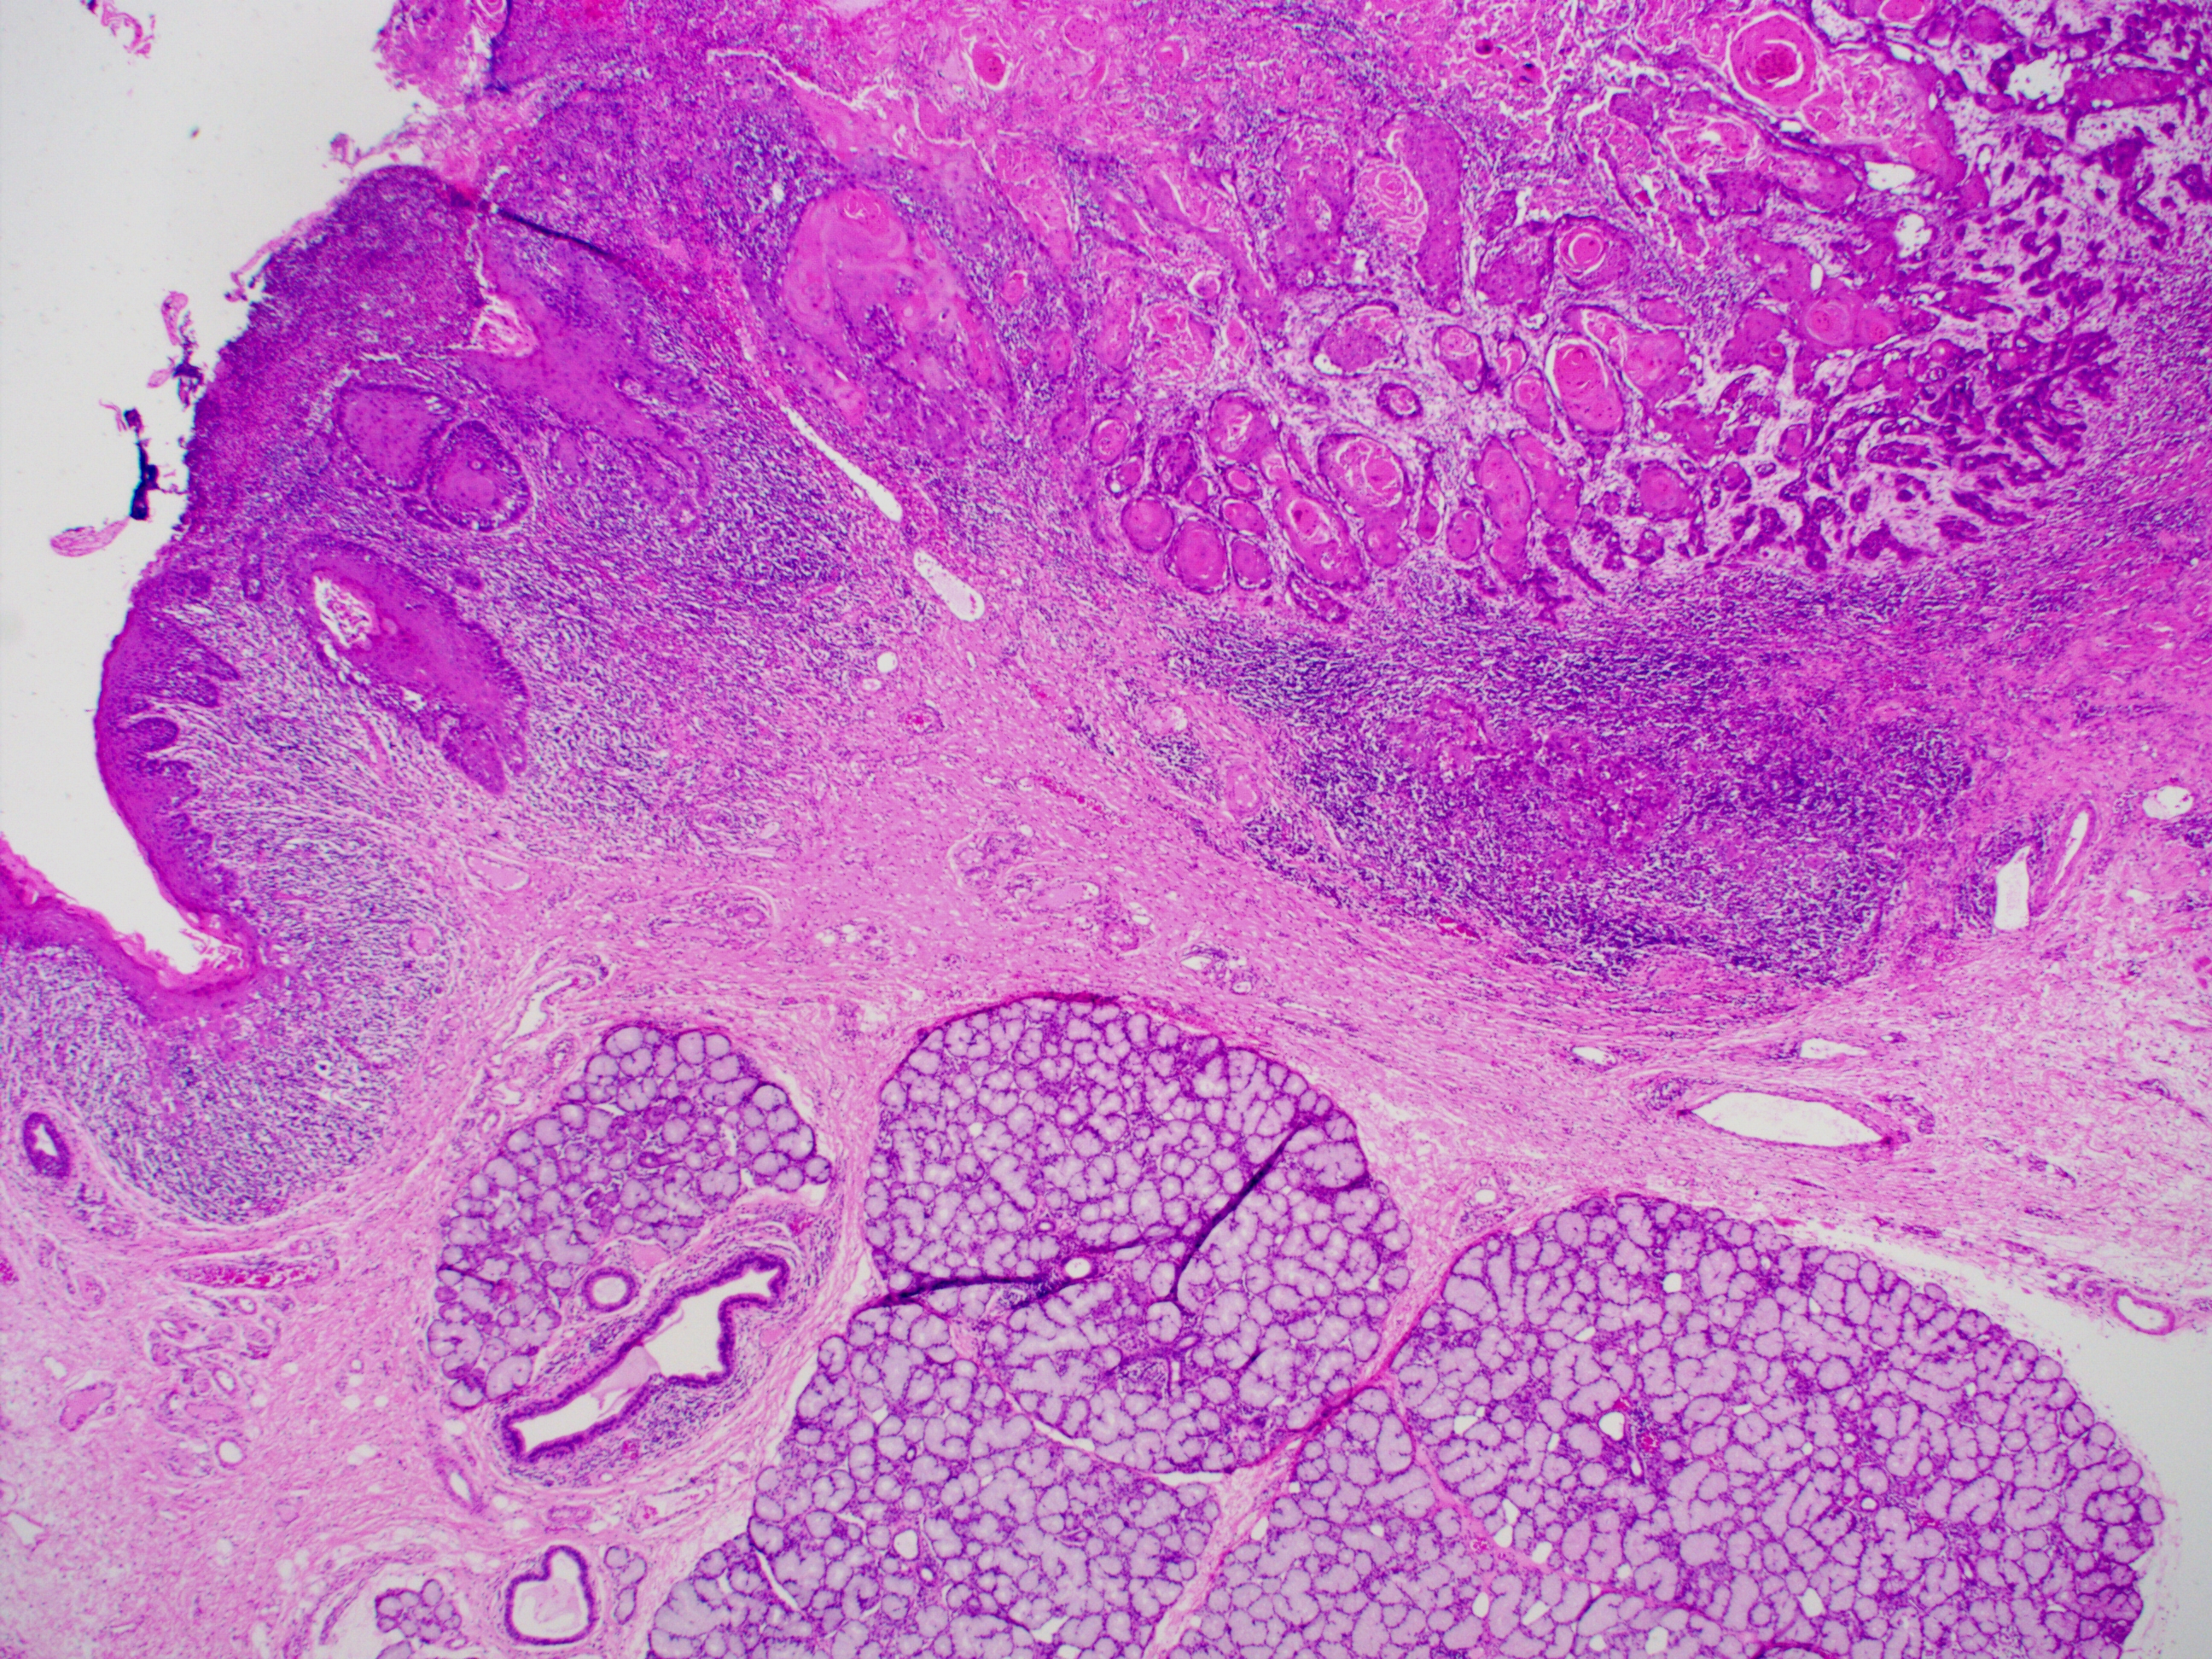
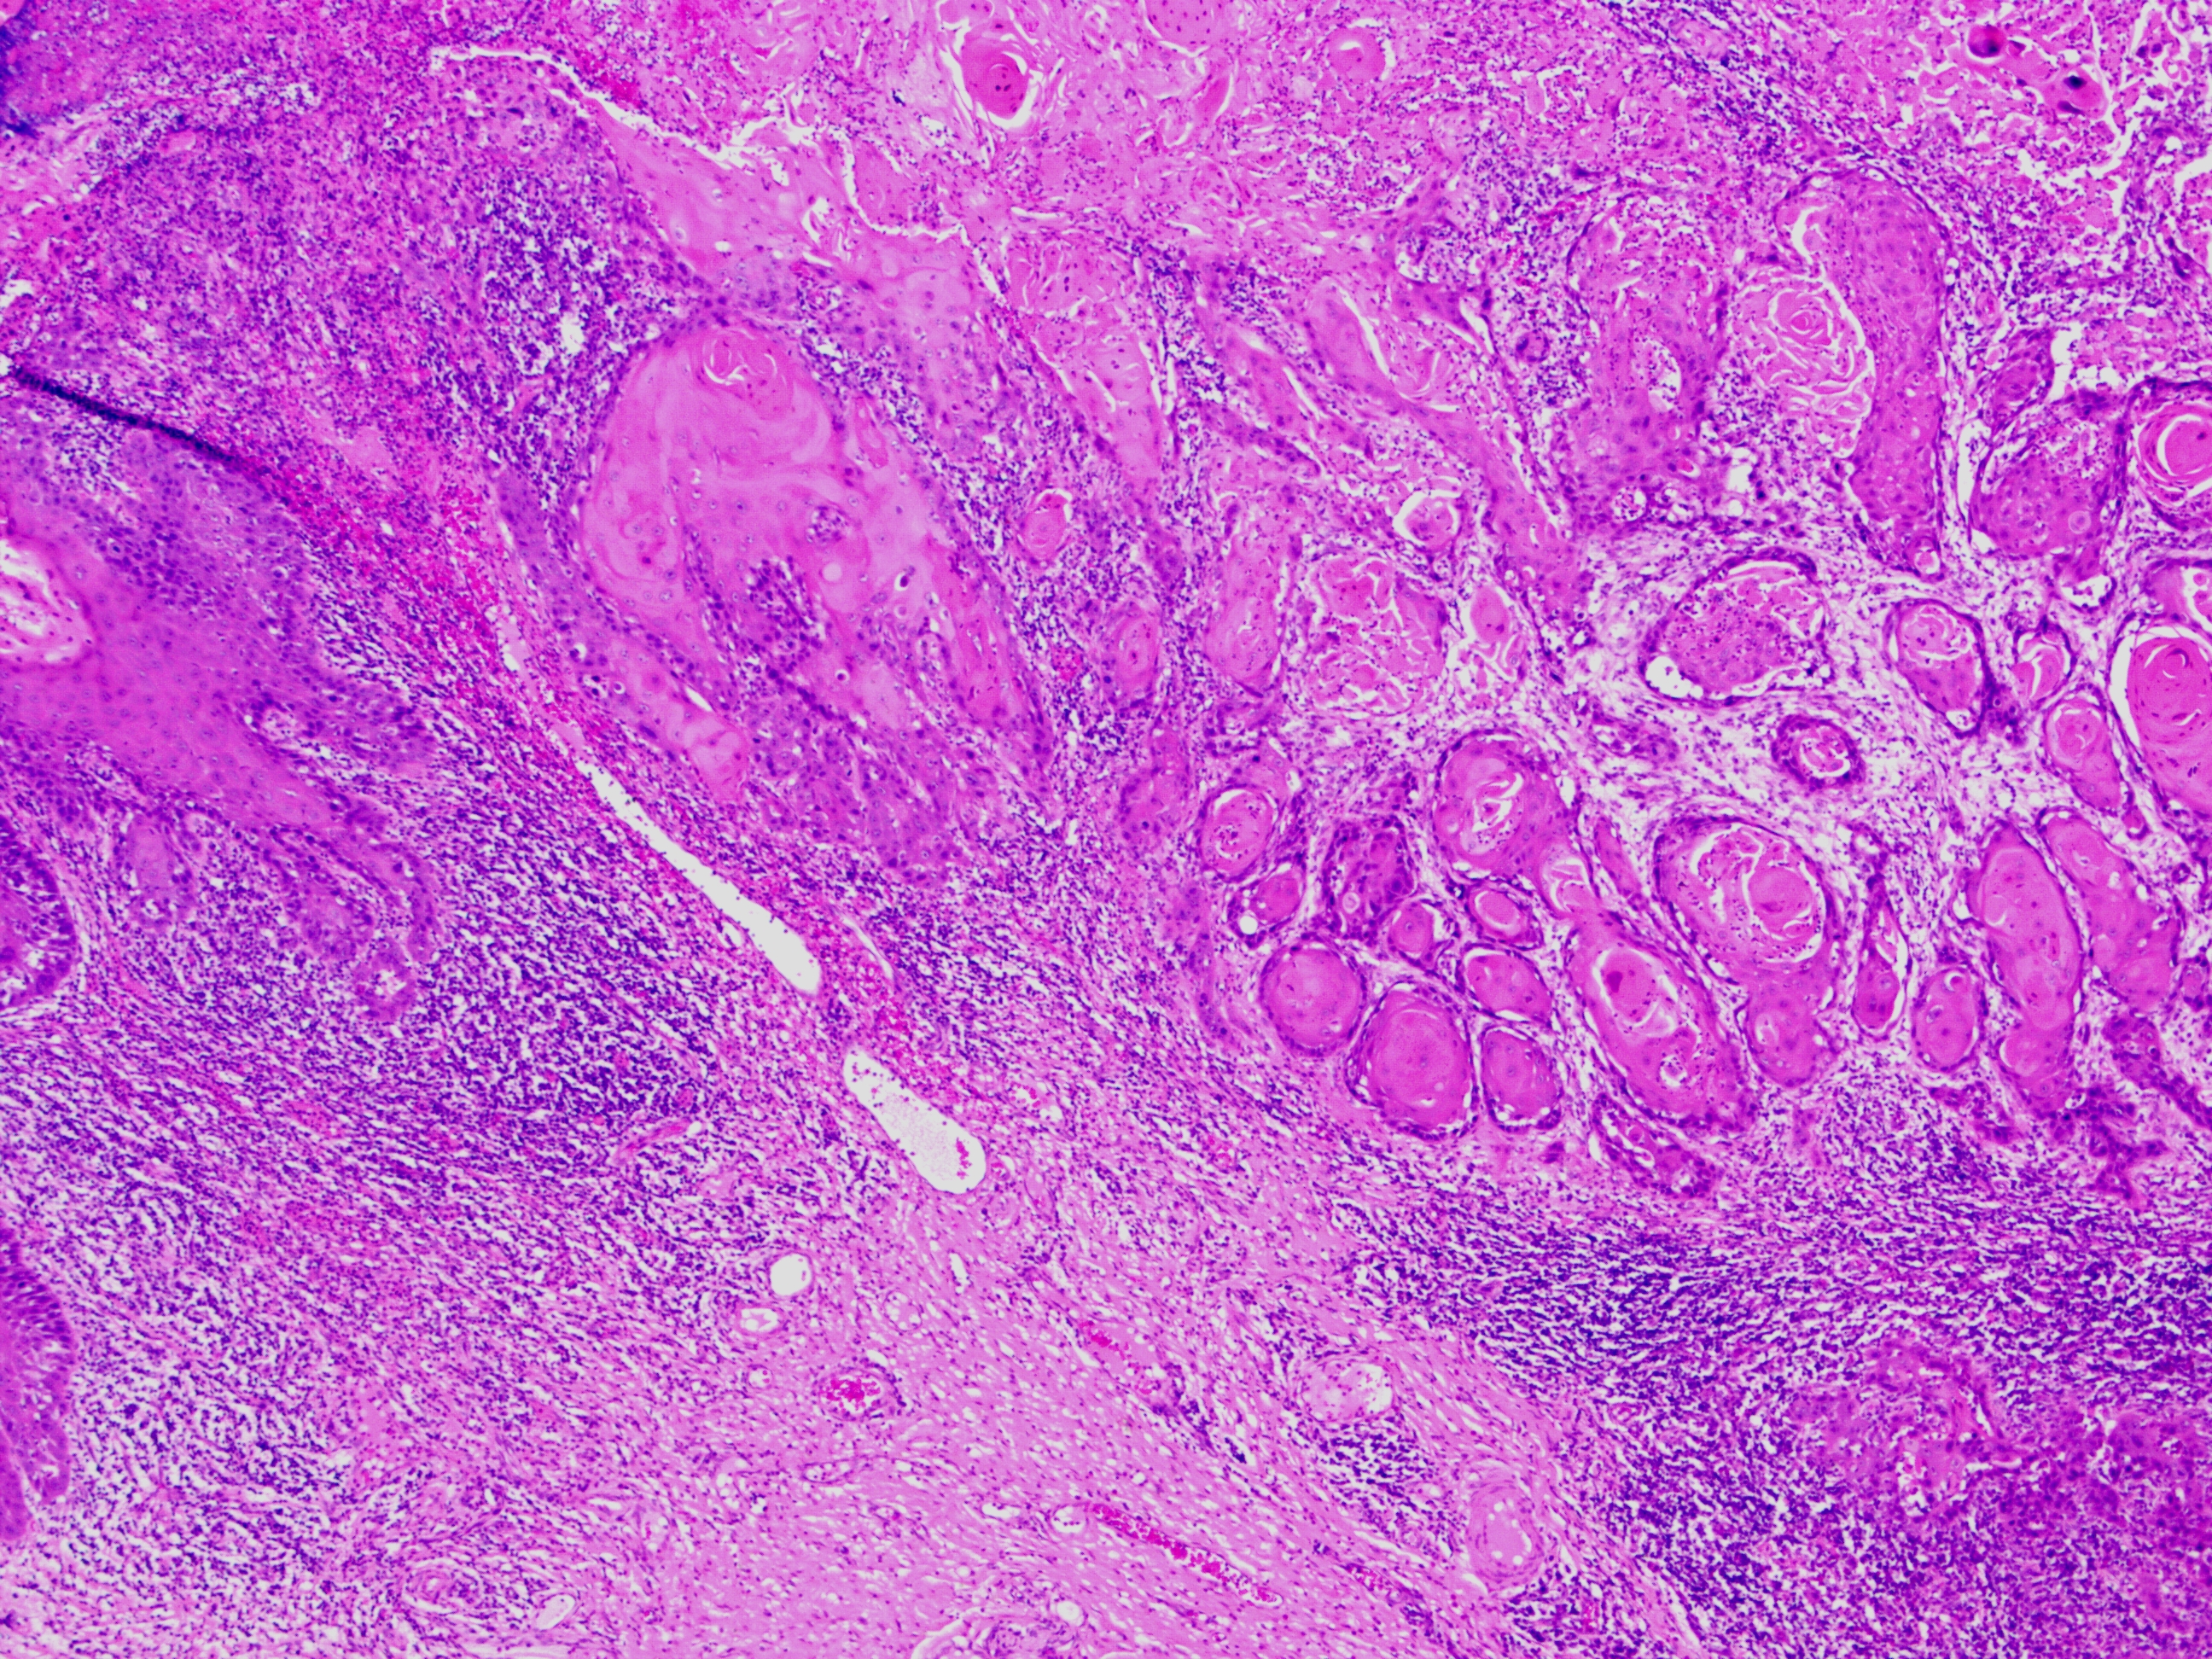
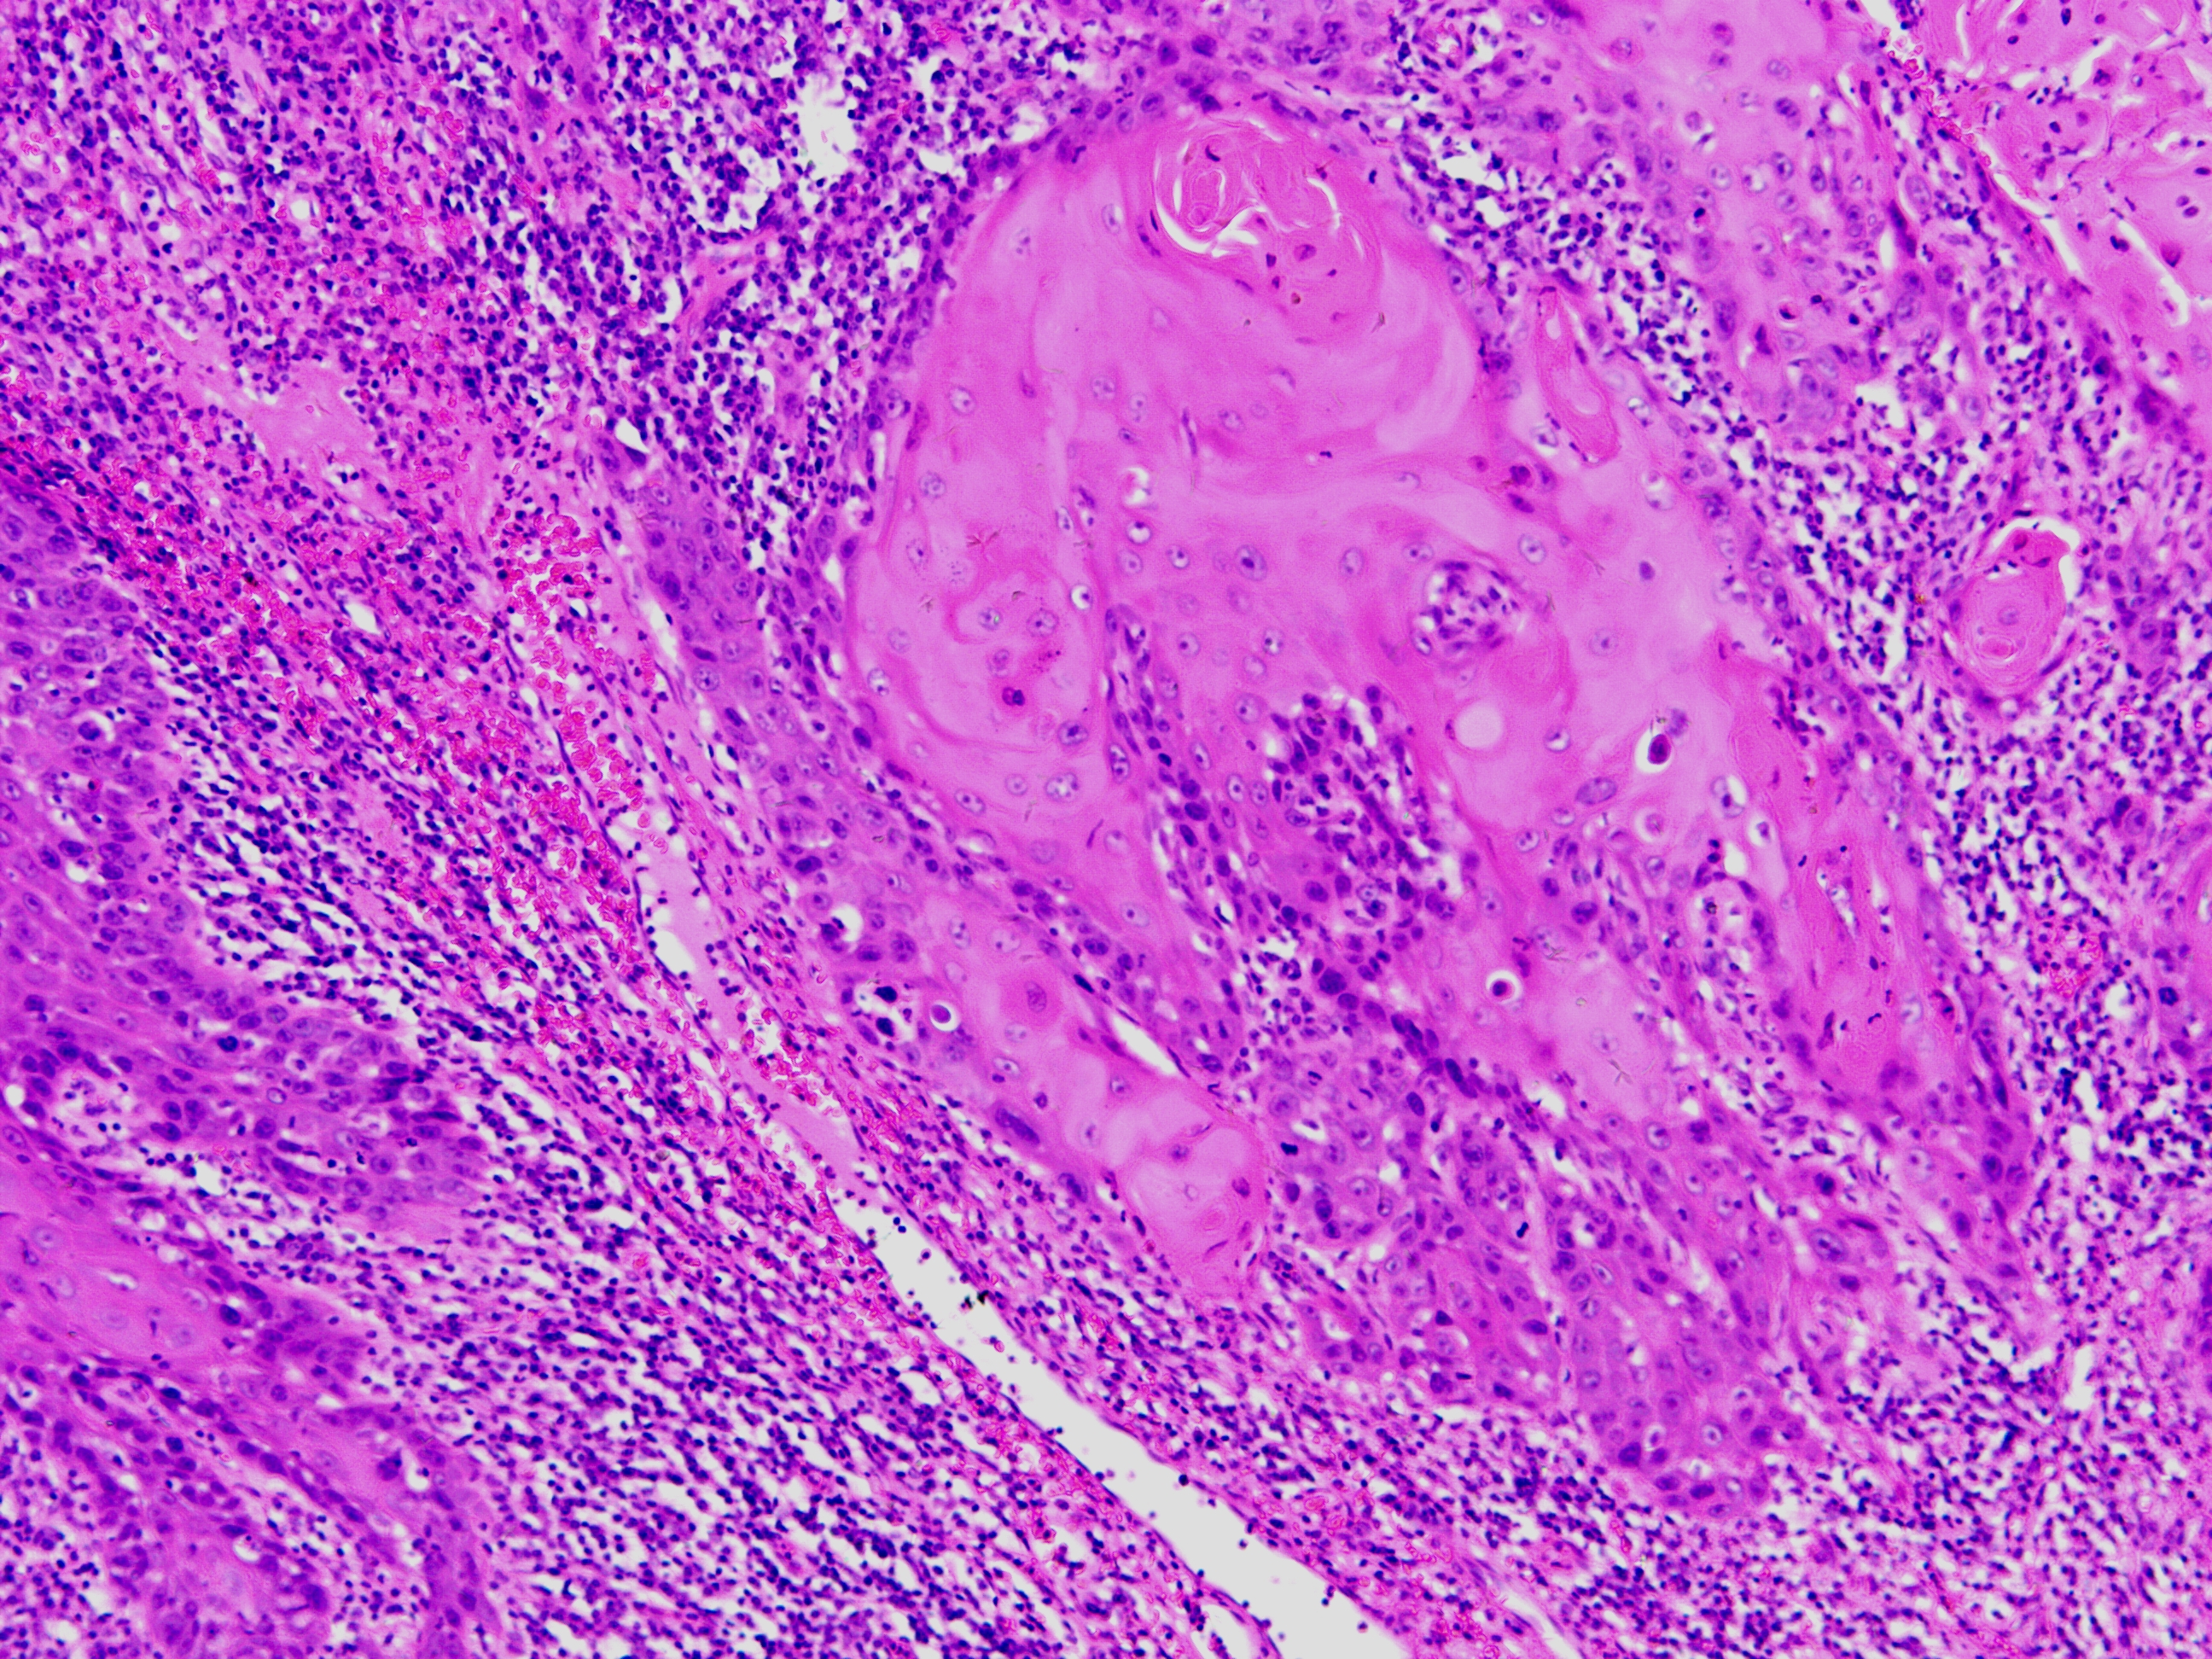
H&E-stained tissue from a patient who had surgery for a lesion of the tongue. The photos show the tumor at ×20, ×40 and ×100, in that order.
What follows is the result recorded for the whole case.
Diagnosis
Well differentiated oral squamous cell carcinoma.